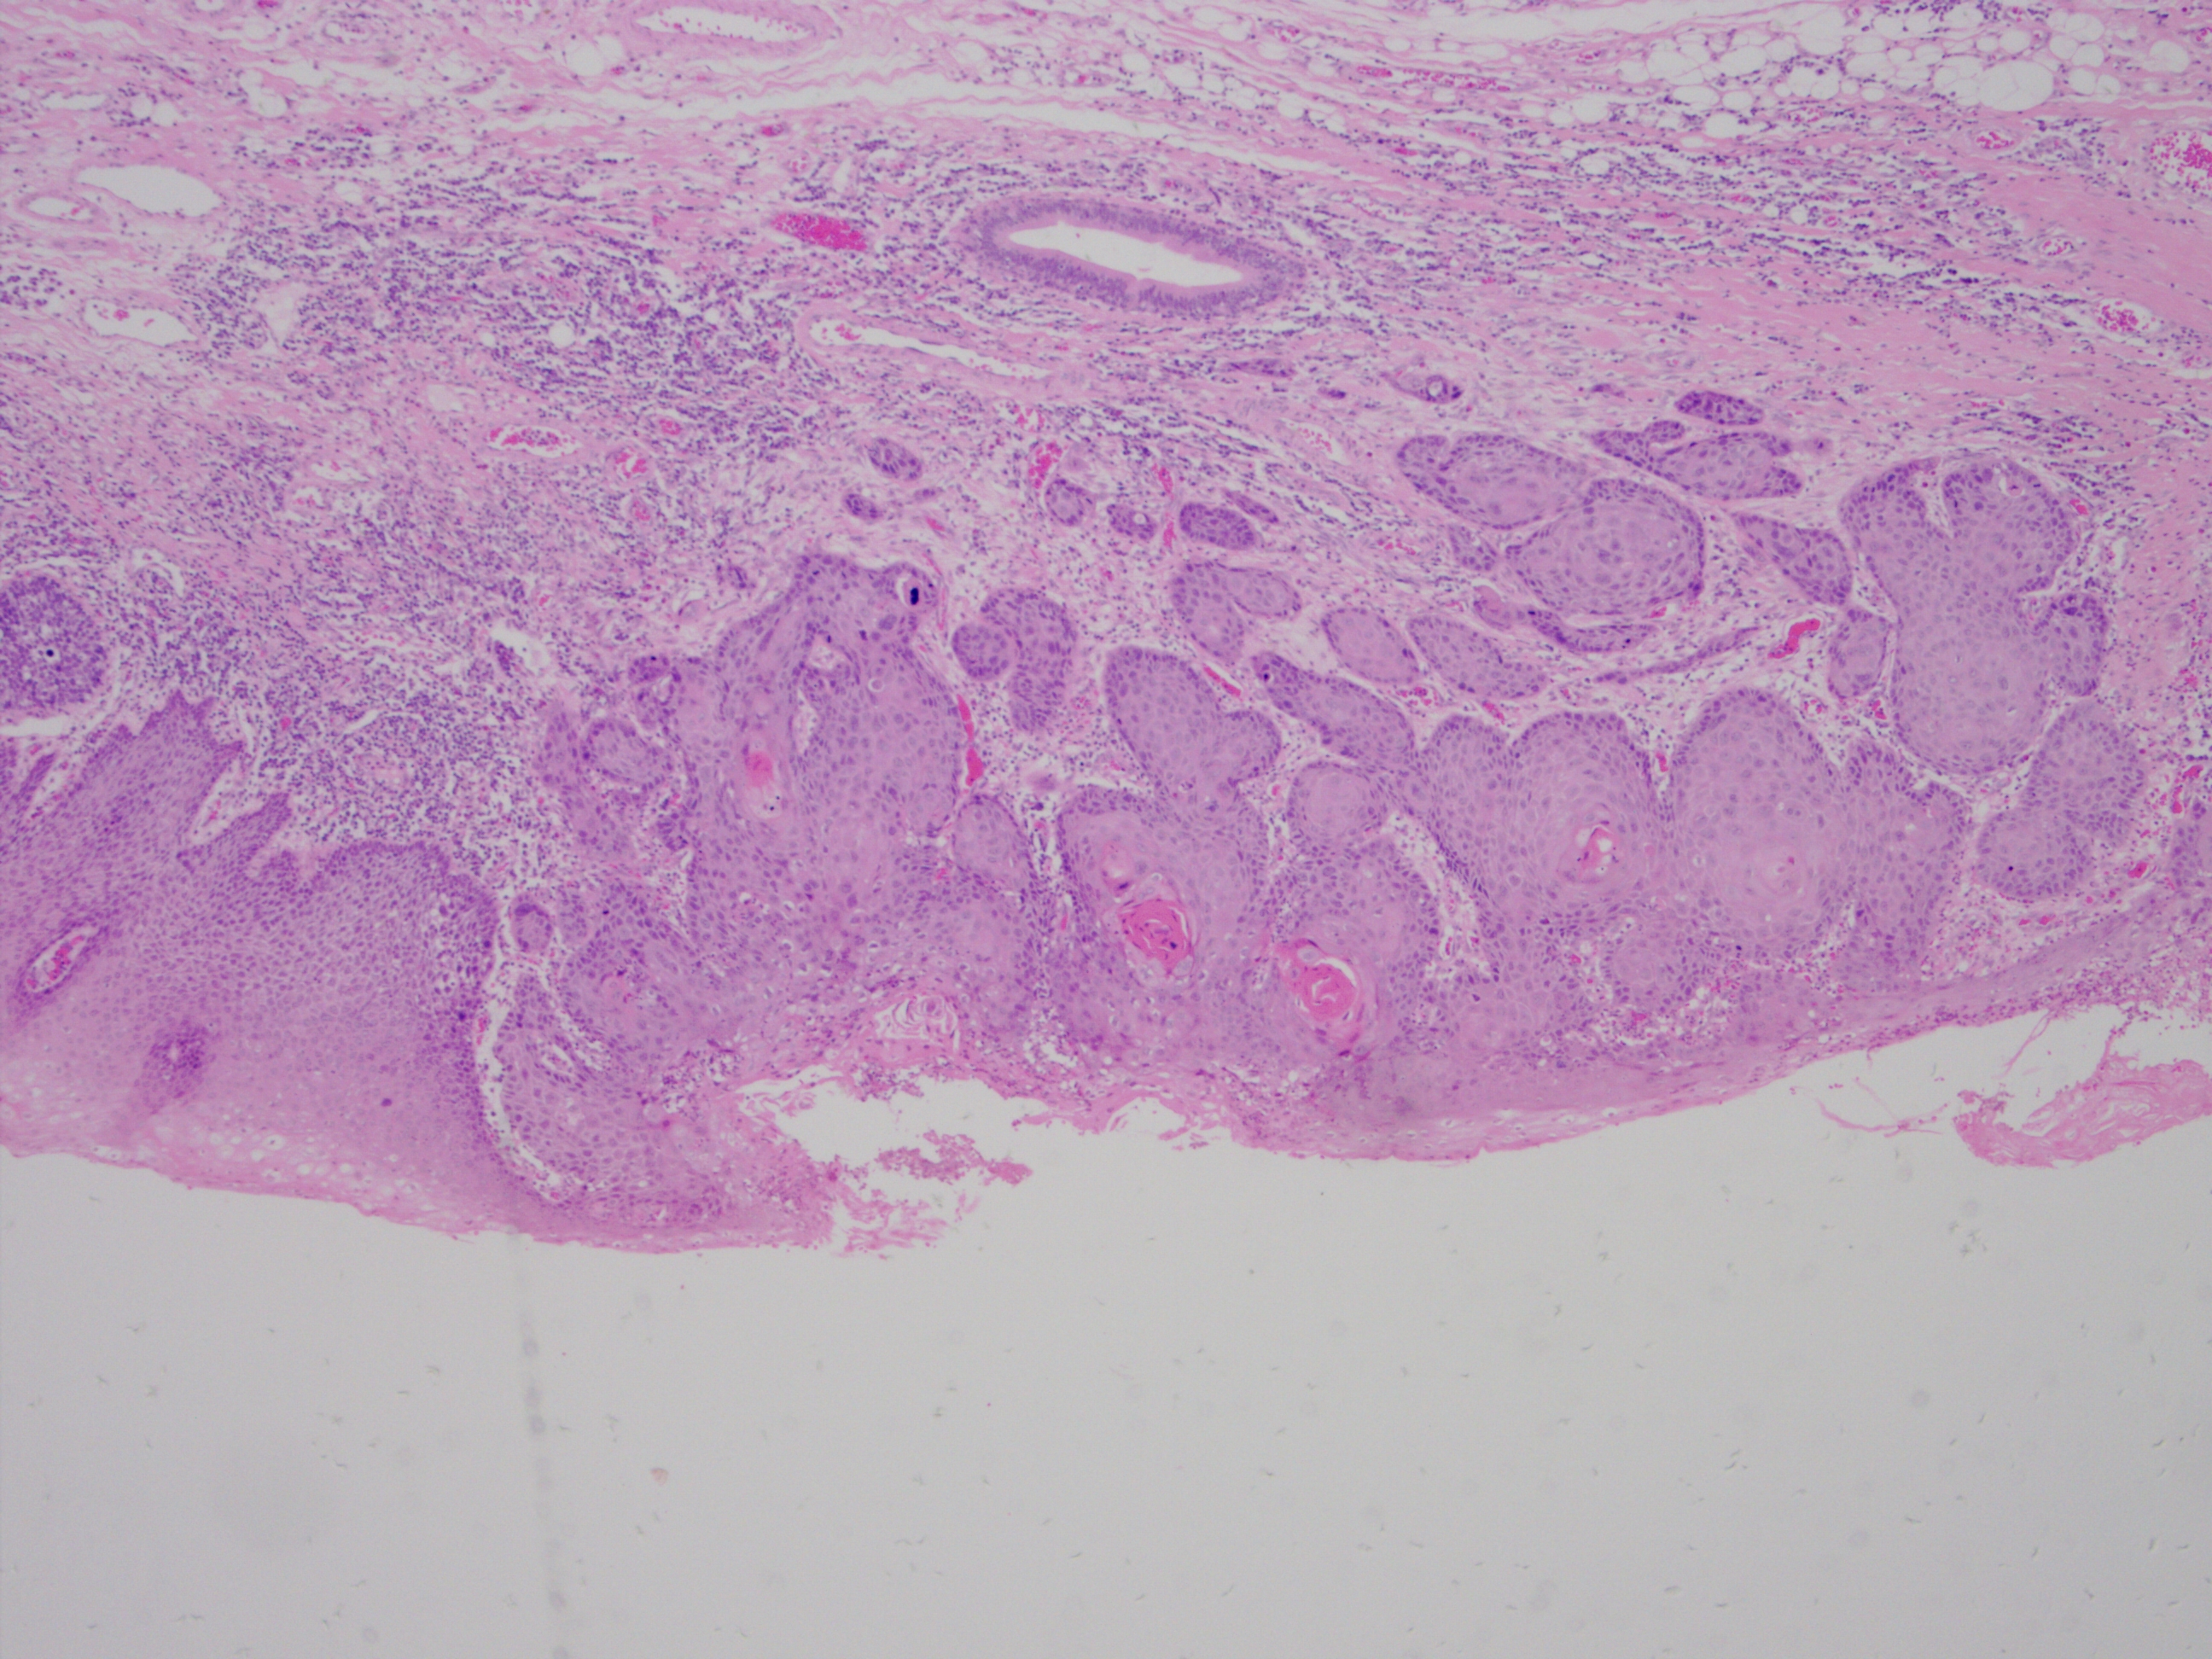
Above: original magnification ×40.
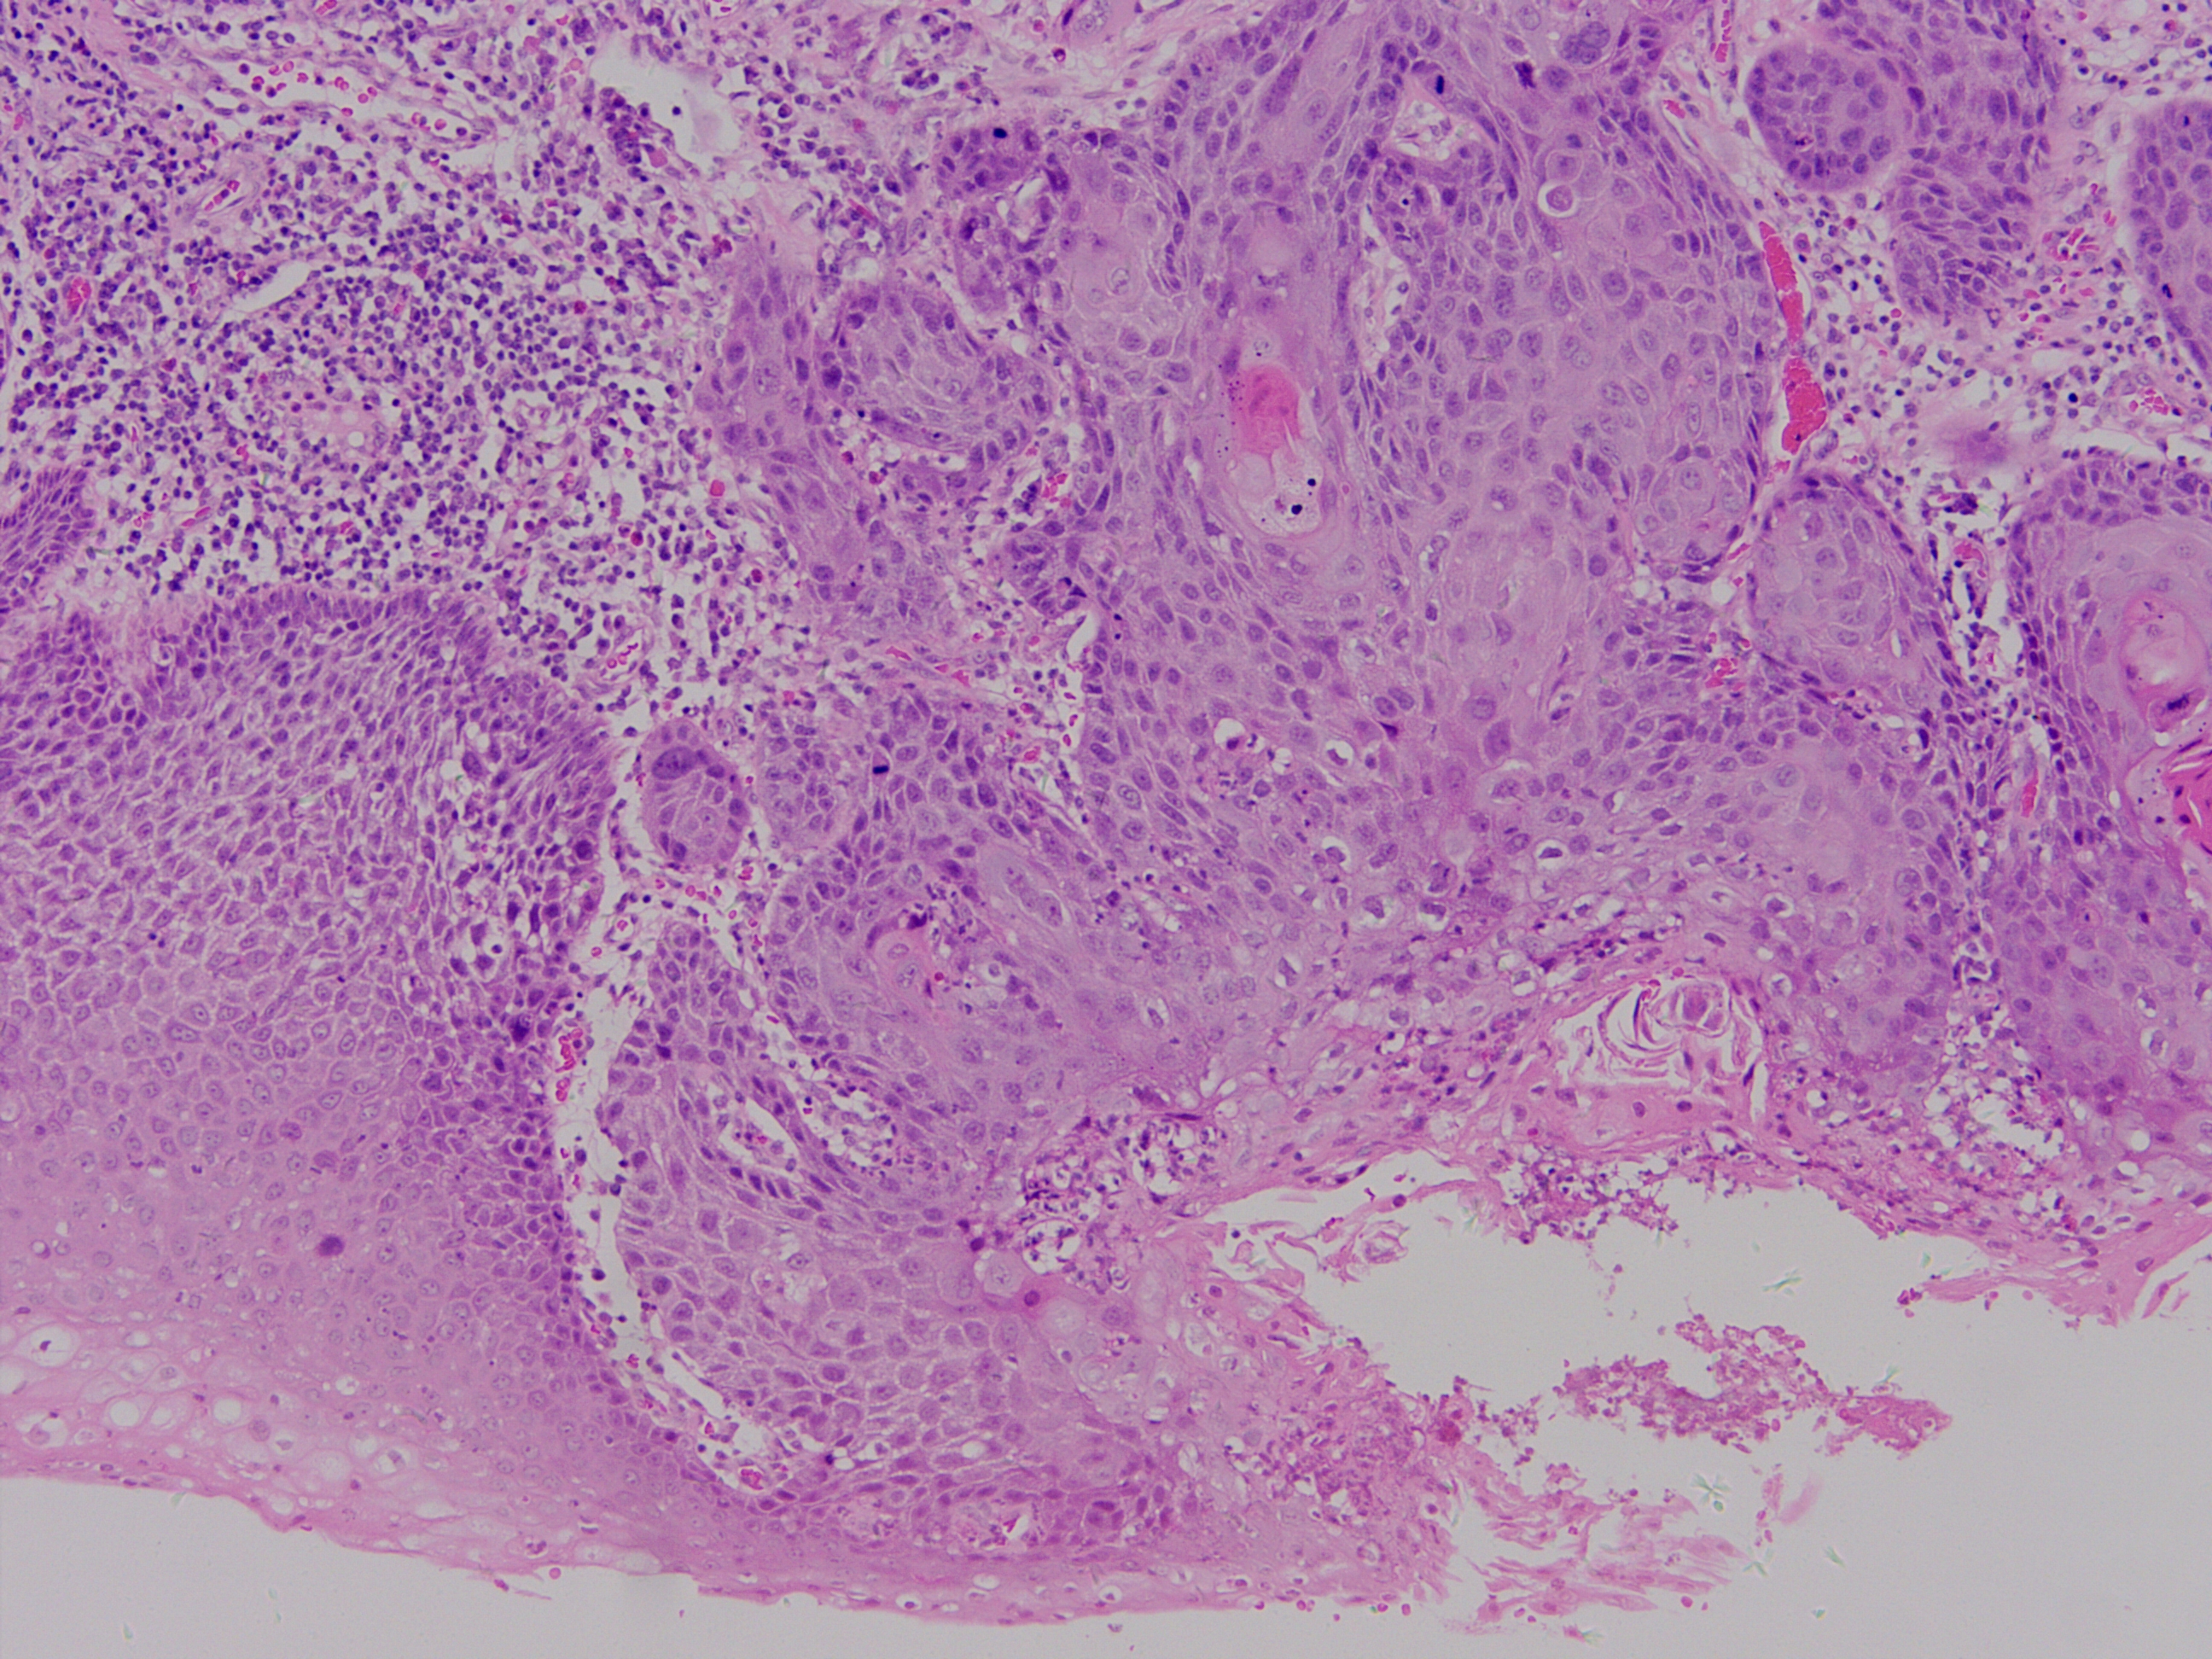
Above: original magnification ×100.
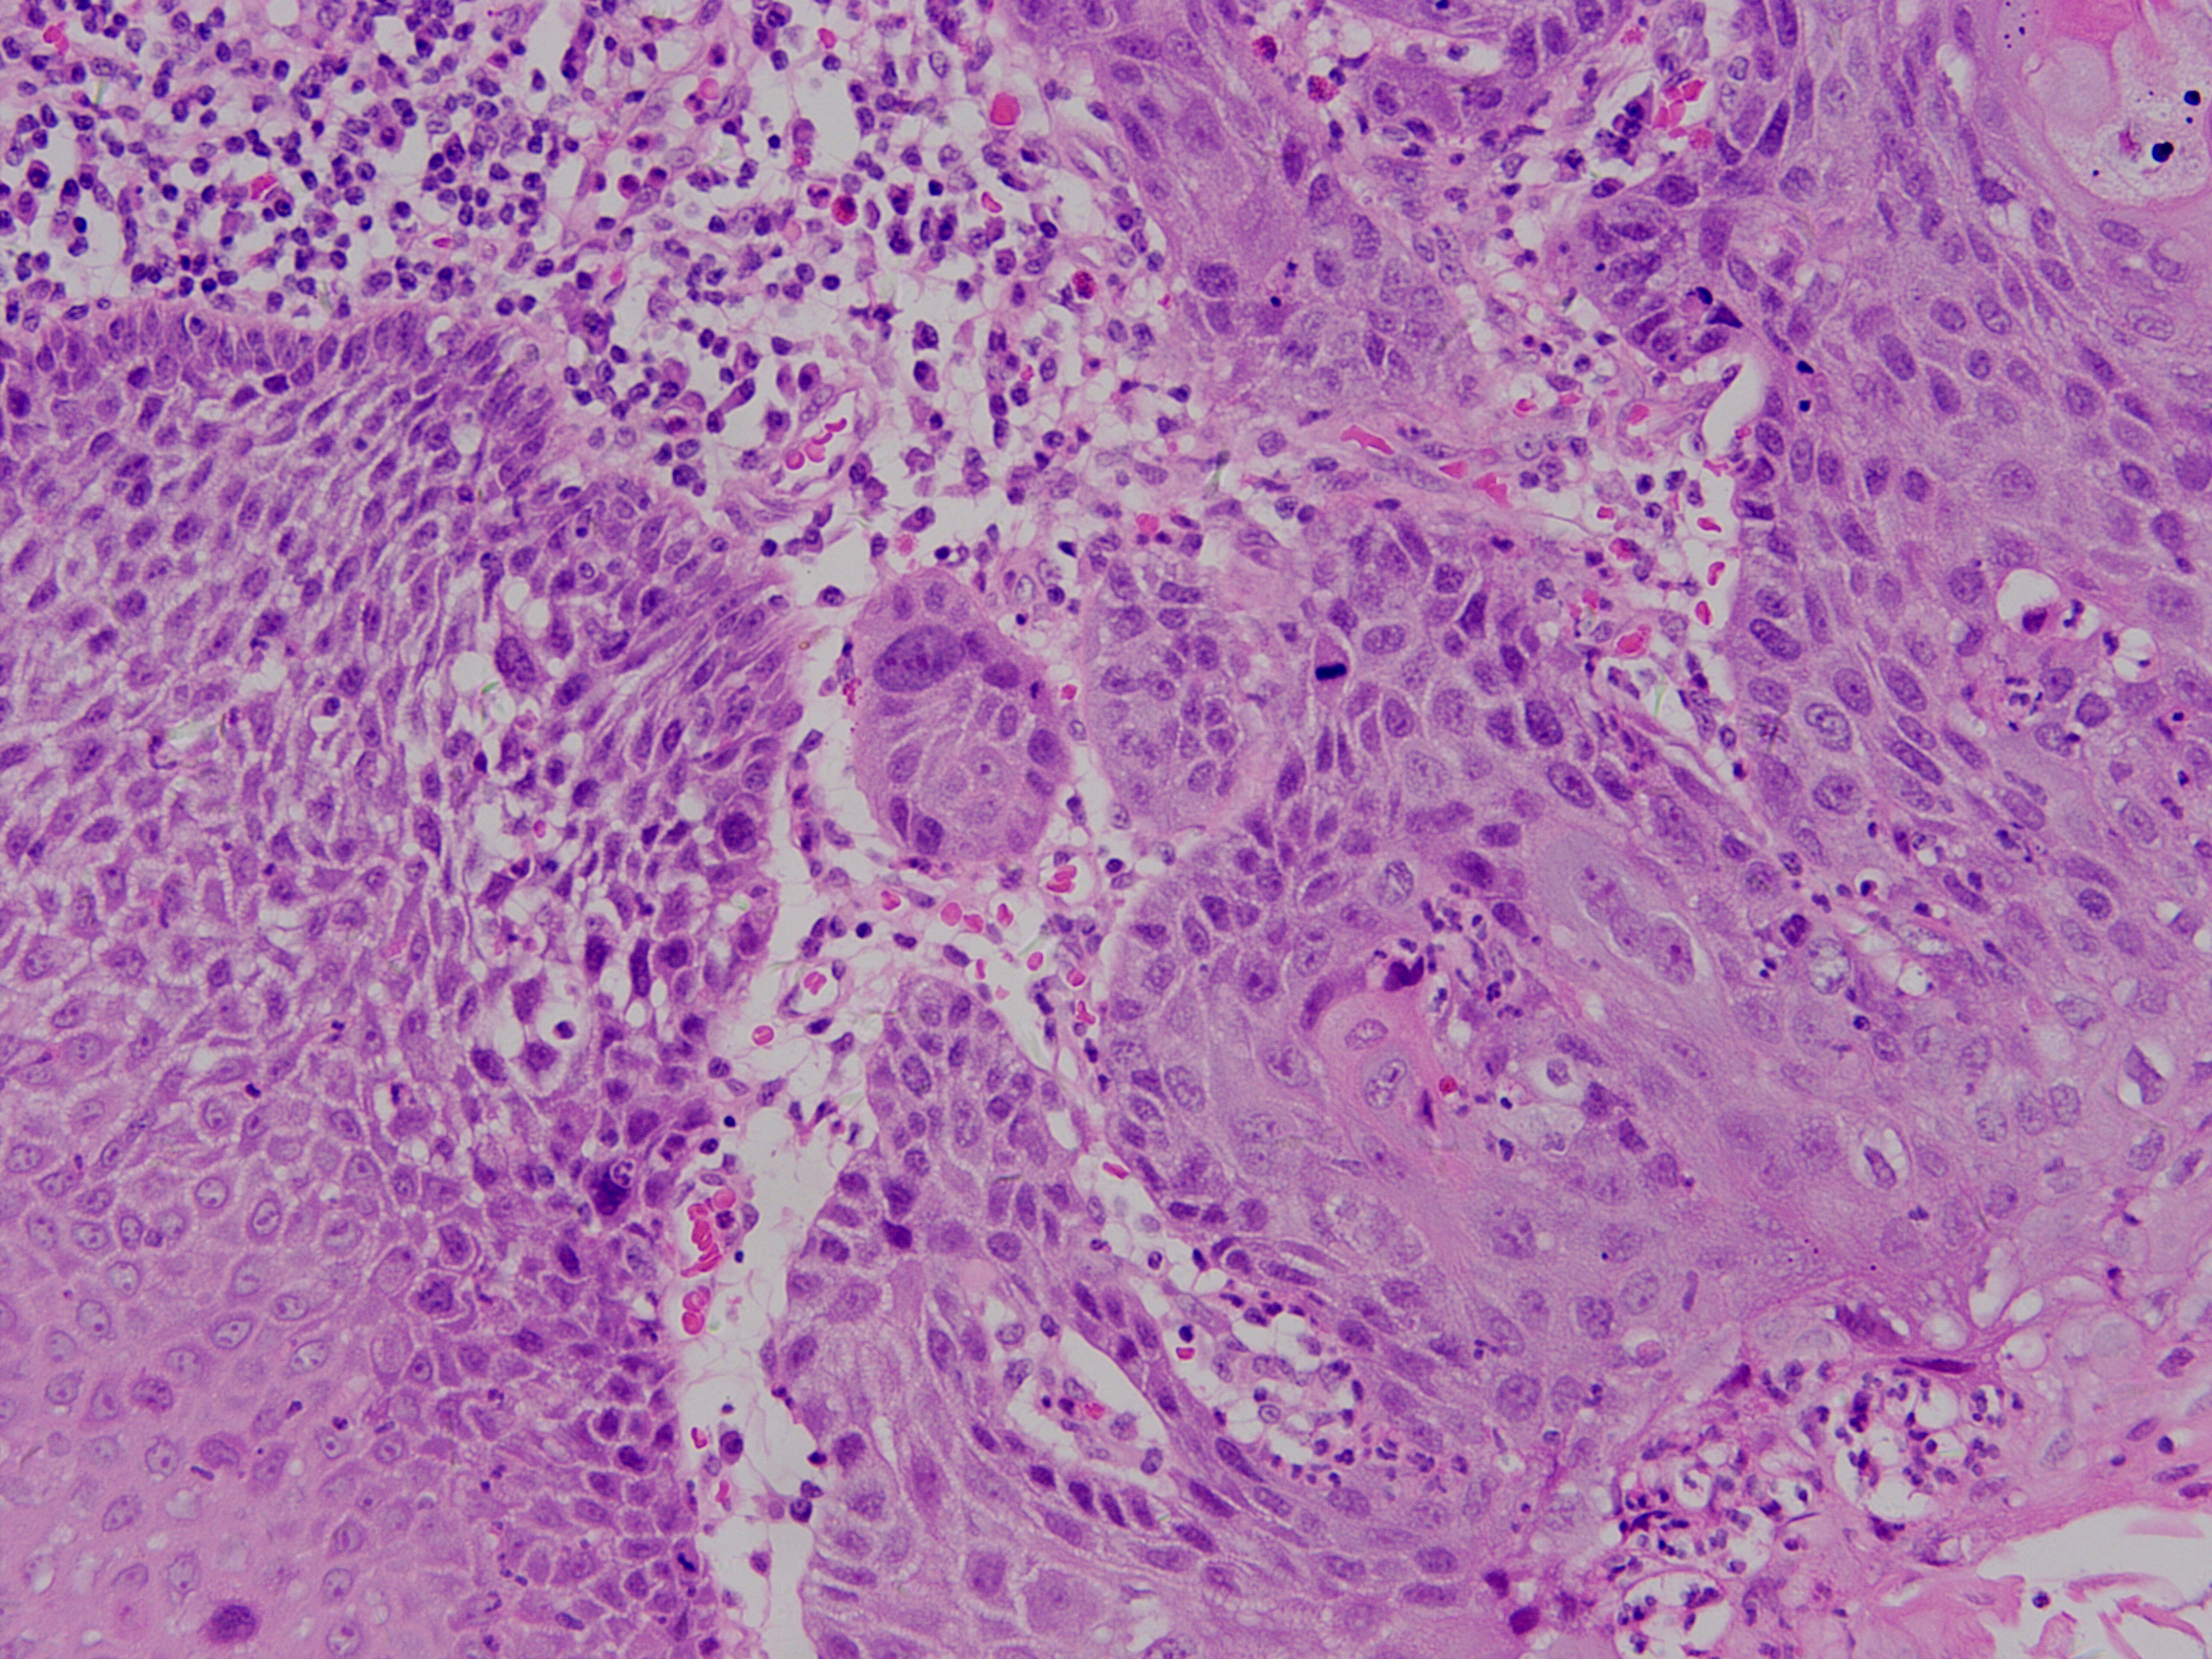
Above: original magnification ×200.
Hematoxylin and eosin section from the oropharynx or palate, with the lesion photographed through the microscope.
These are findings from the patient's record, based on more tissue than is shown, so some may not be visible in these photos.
{
  "diagnosis": "squamous cell carcinoma",
  "differentiation": "moderately differentiated",
  "recorded_in_chart": {
    "vascular_invasion": false,
    "perineural_invasion": false,
    "lymph_node_metastasis": true,
    "resection_margin": "clear of tumor"
  }
}